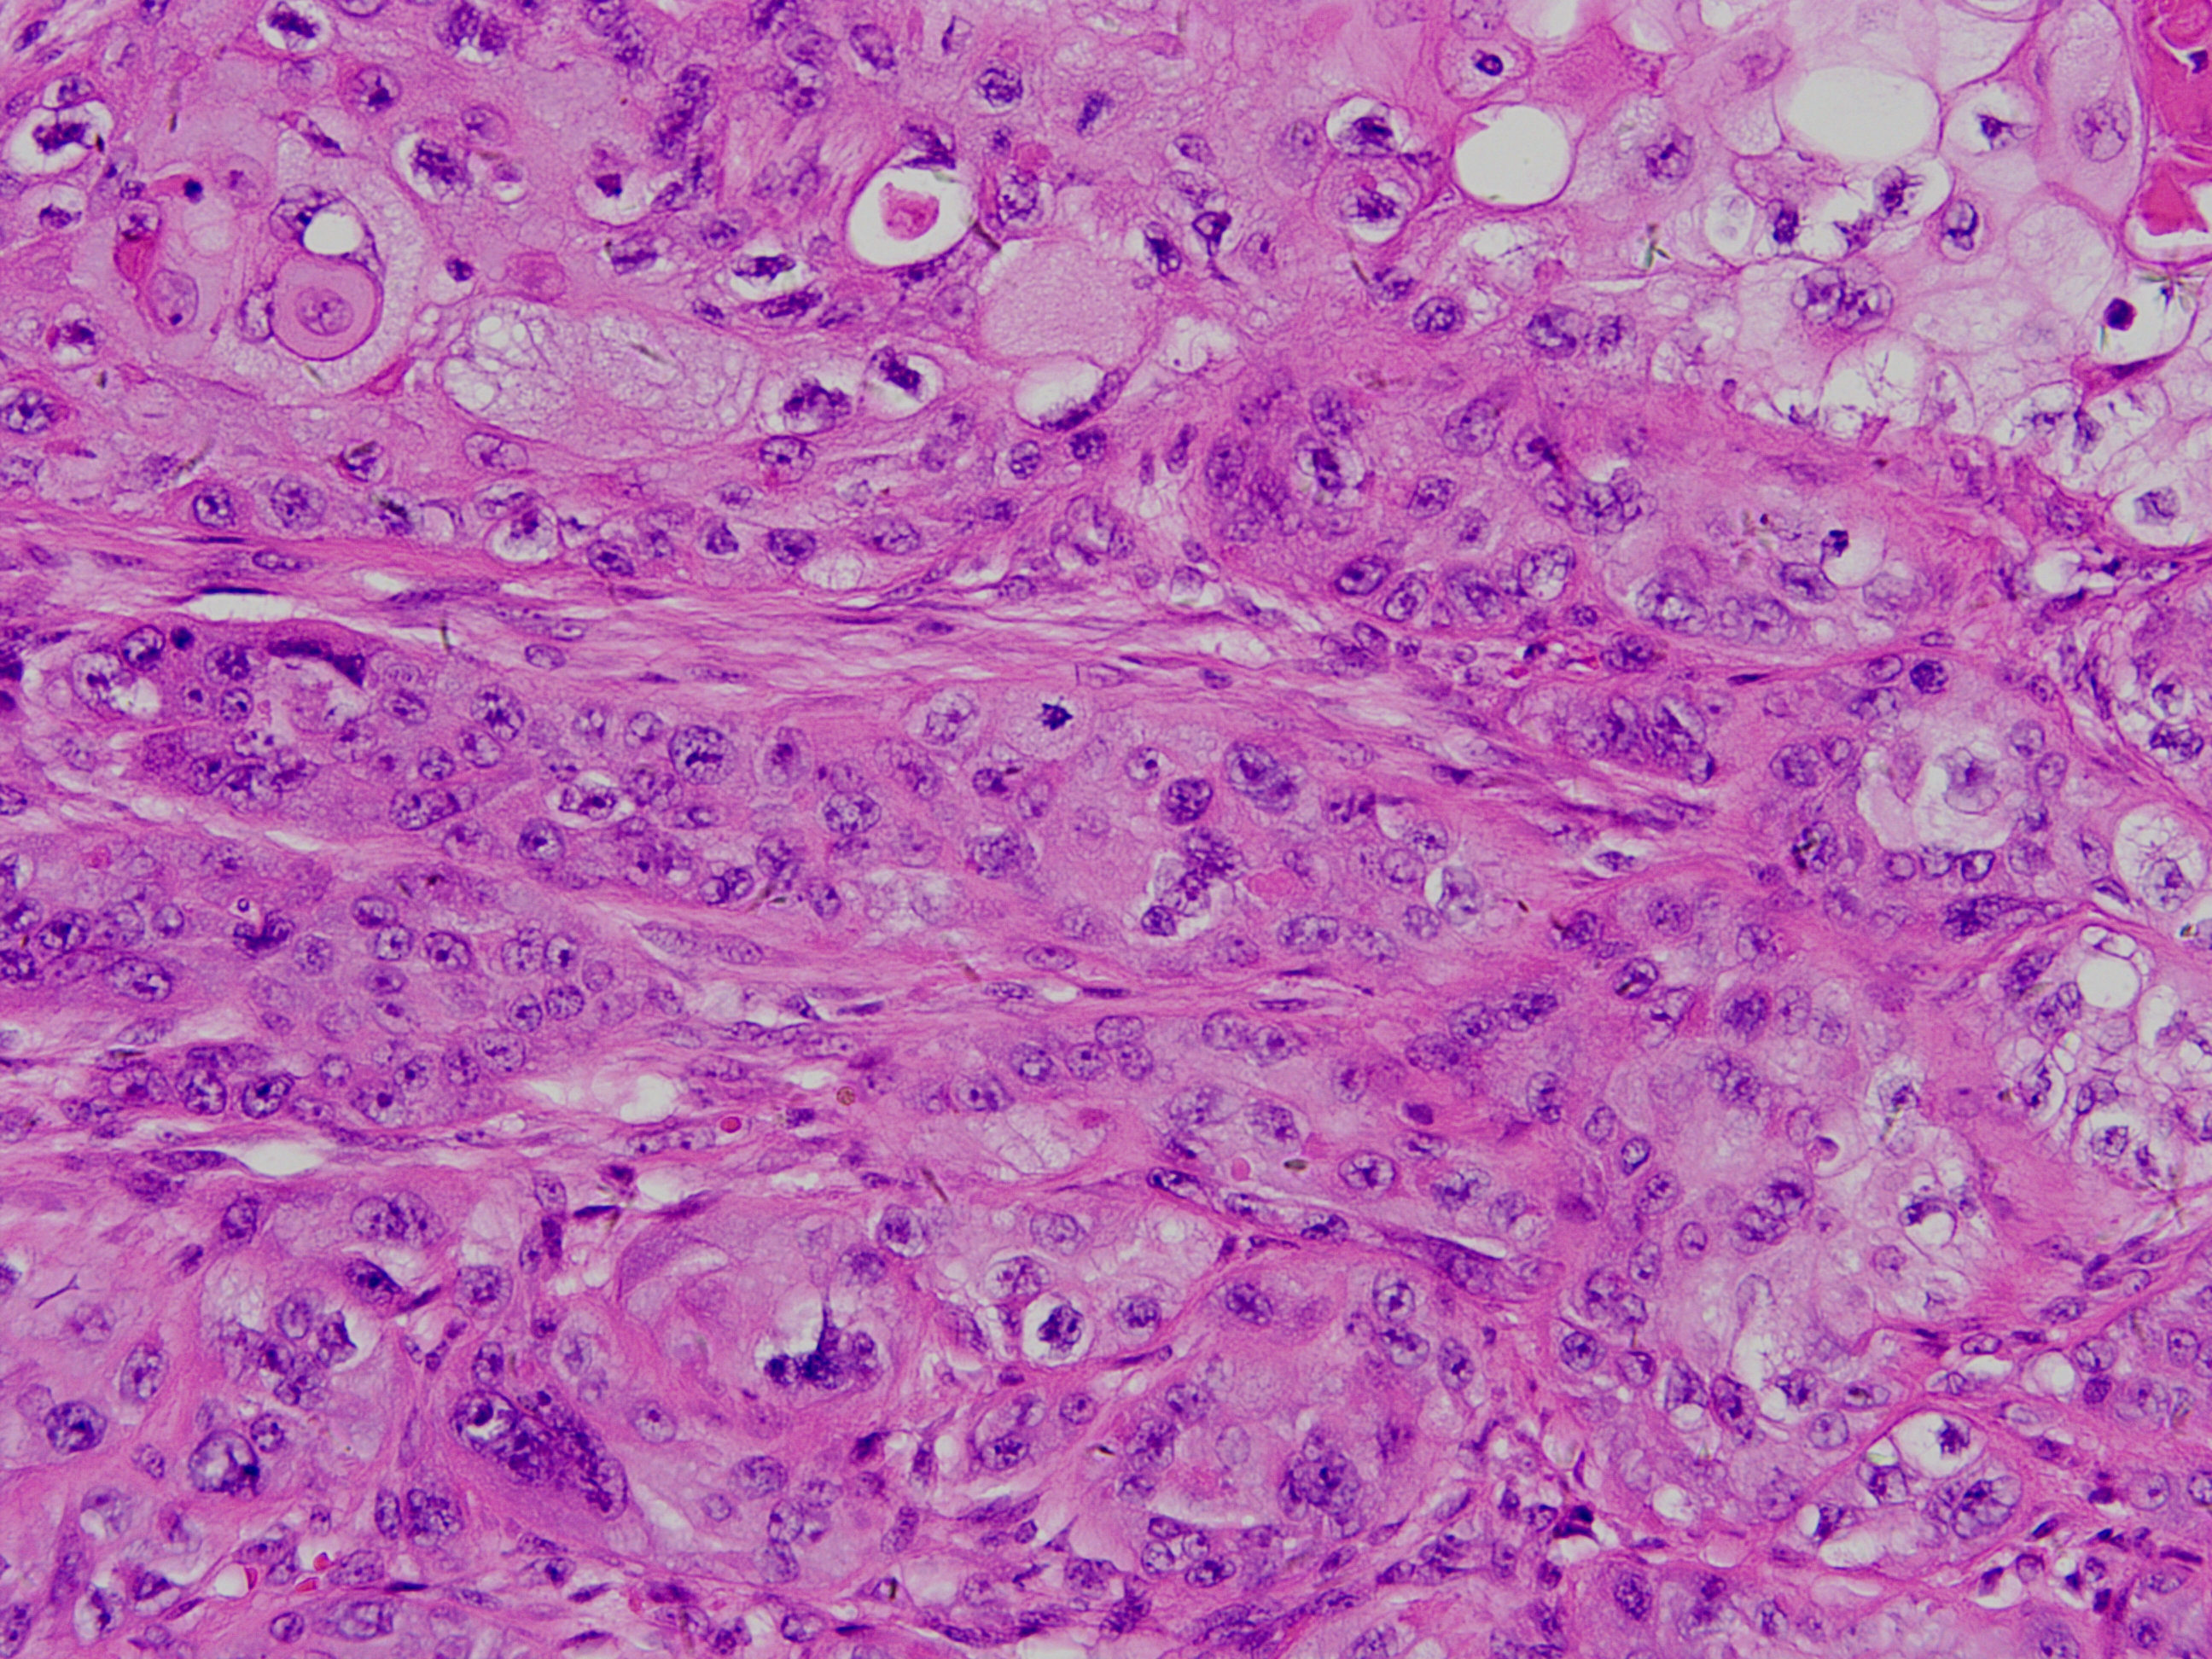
Image 1: H&E stain, total magnification 200×.
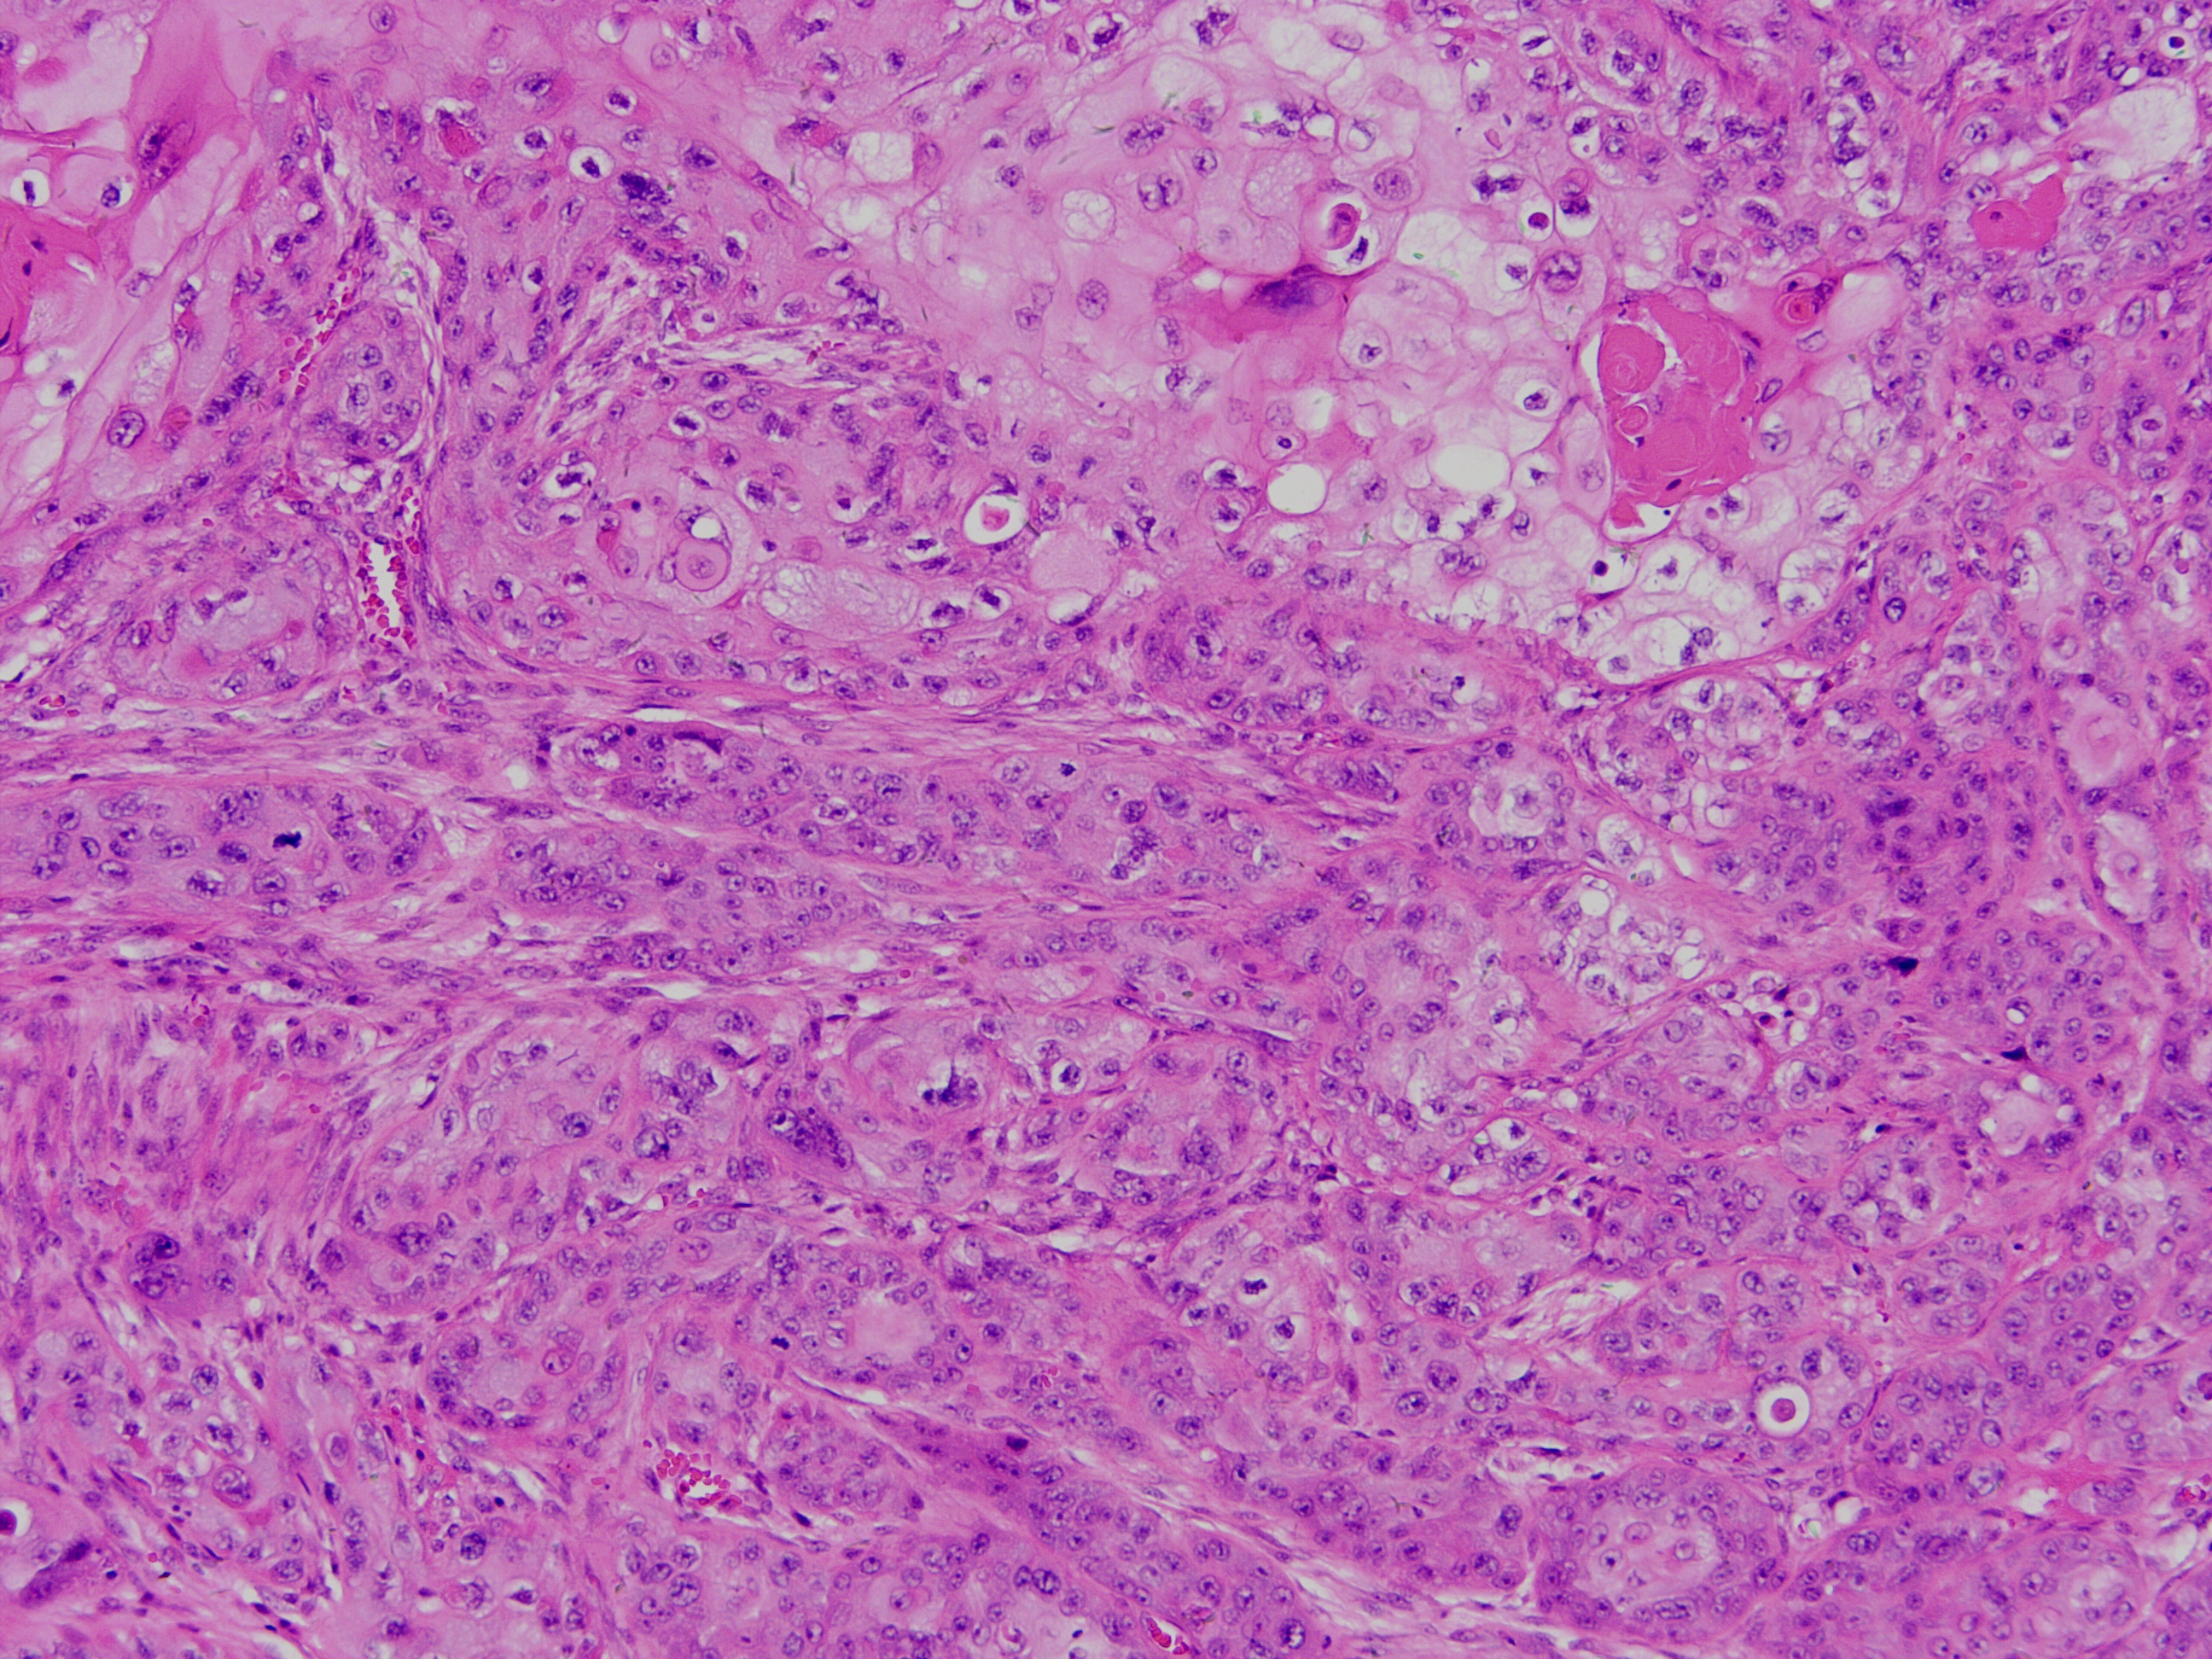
Image 2: H&E stain, total magnification 100×.
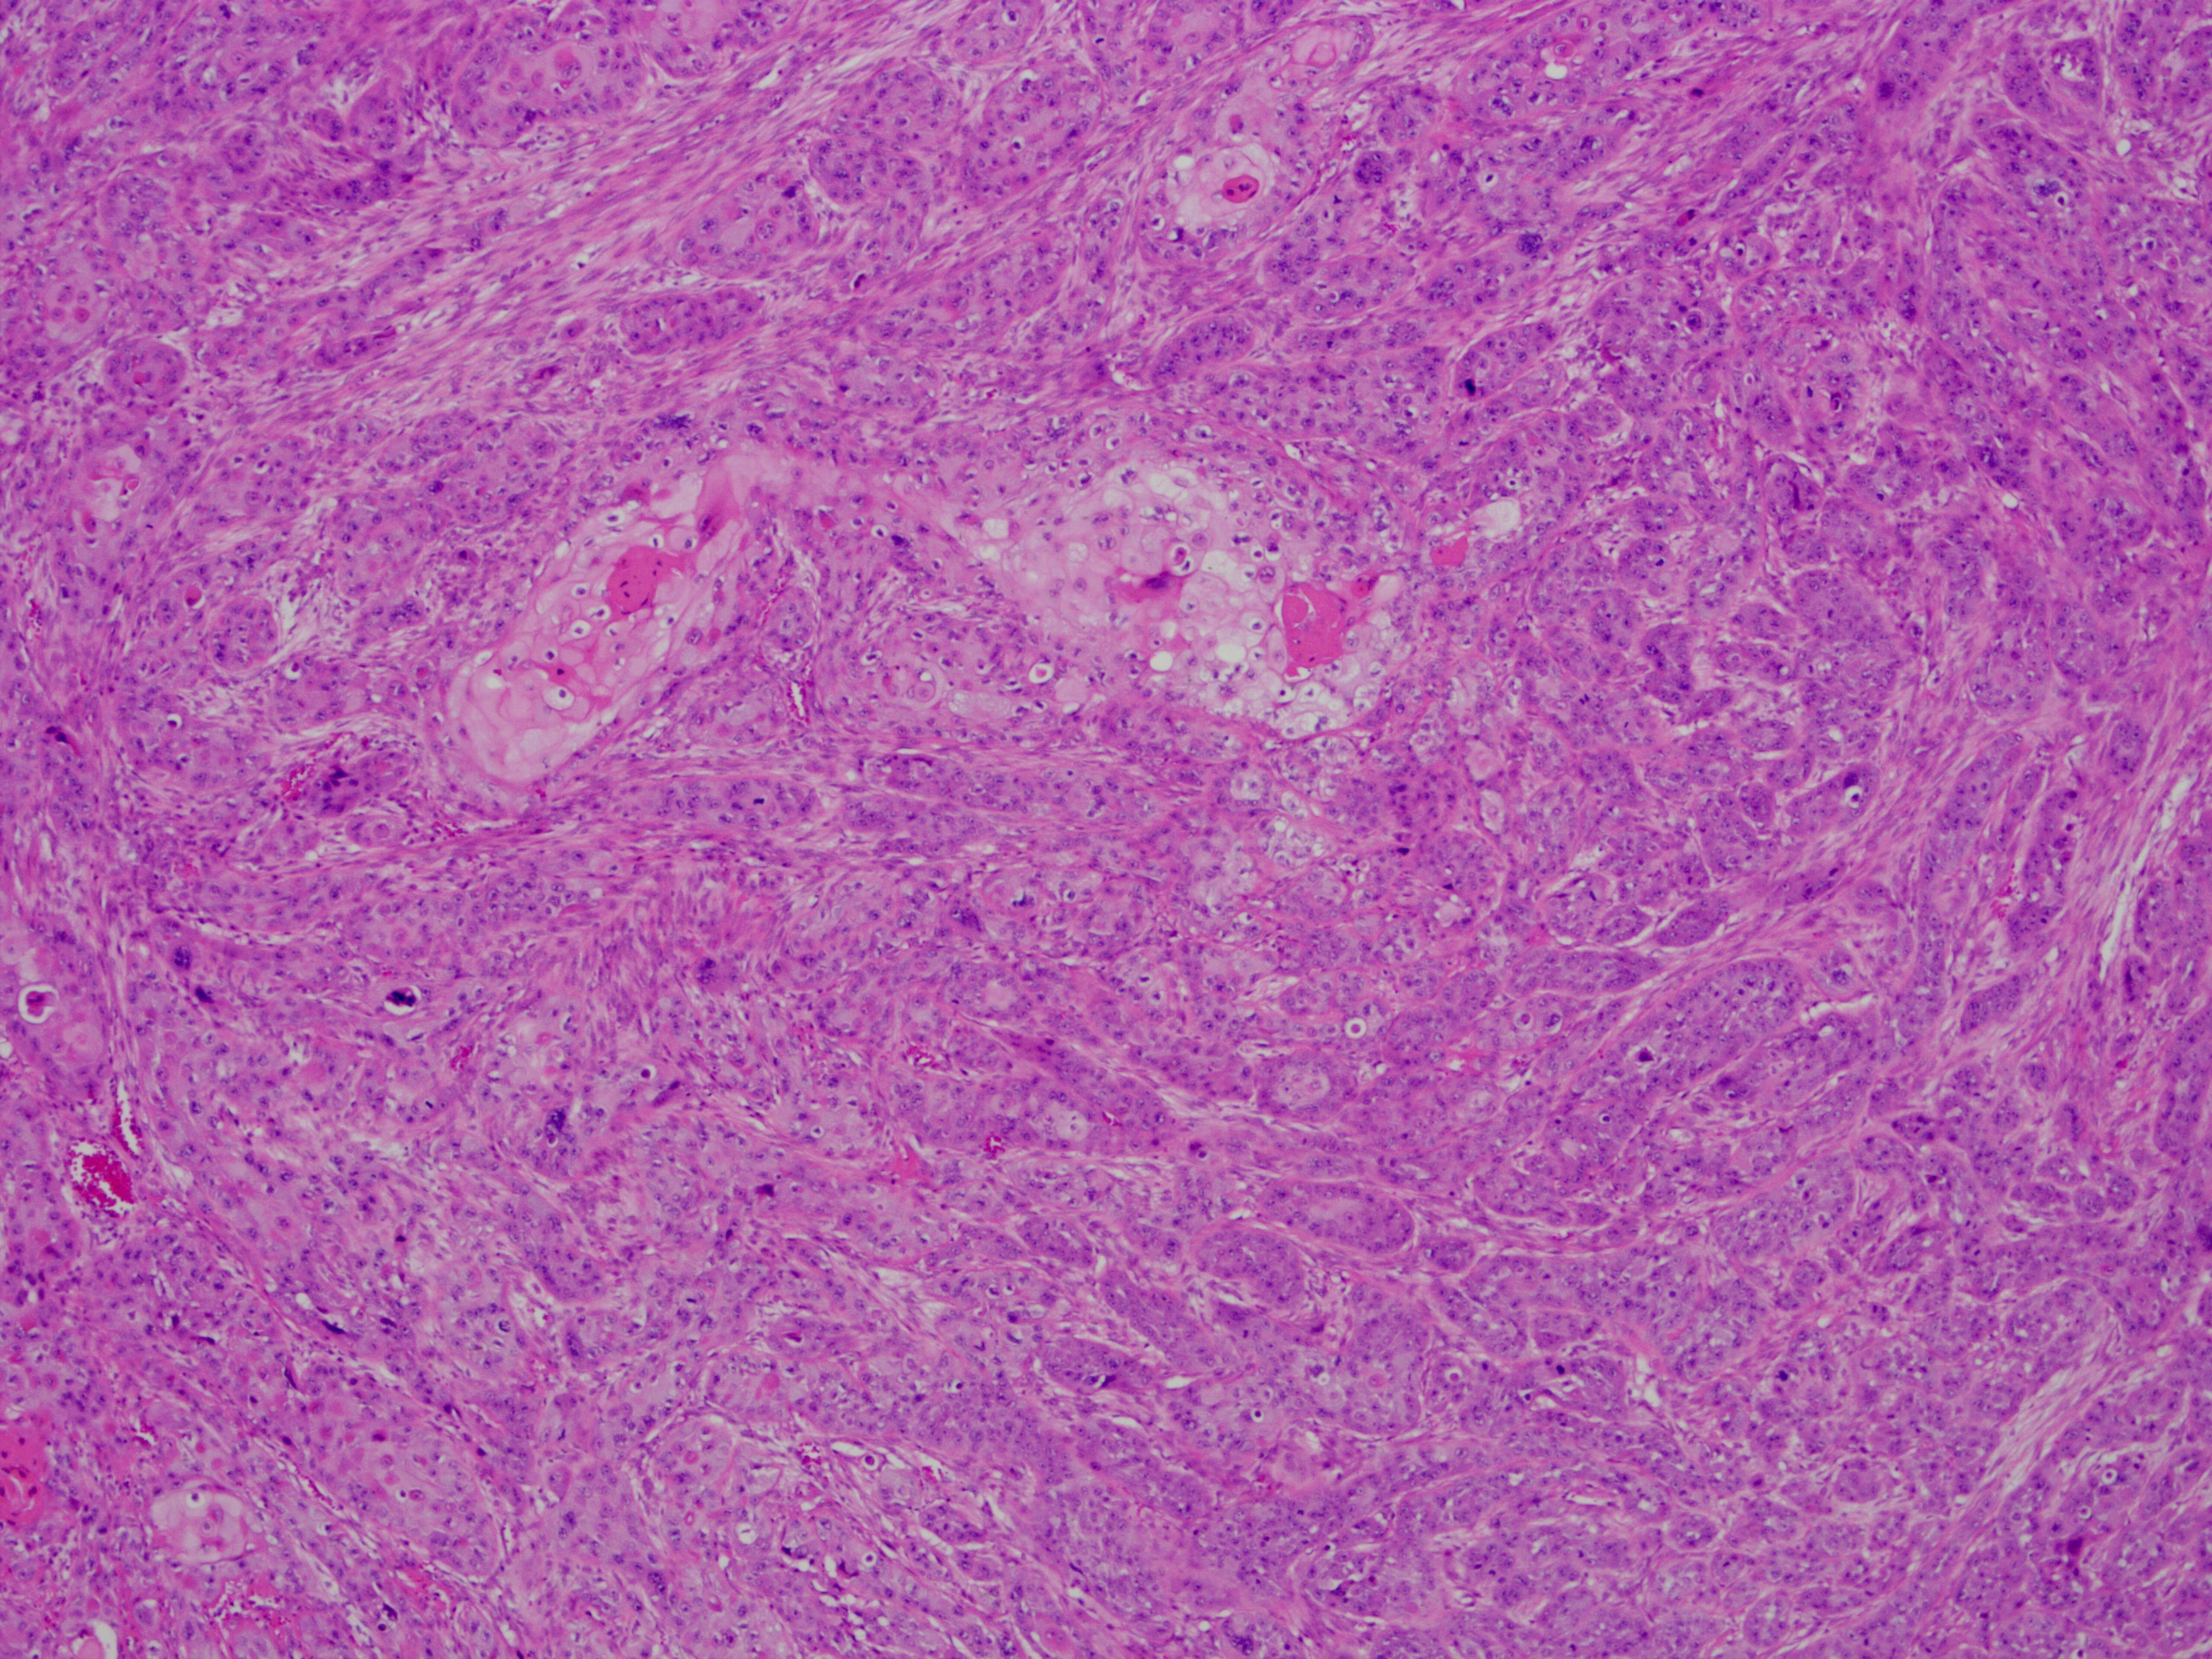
Image 3: H&E stain, total magnification 40×.
Histology of a lesion of the tongue (H&E). The pathologist photographed the central part of the tumor.
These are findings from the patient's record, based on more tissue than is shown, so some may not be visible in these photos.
The diagnosis is moderately differentiated squamous cell carcinoma (G2). The record also documents perineural invasion. The record does not list vascular invasion or metastasis to head and neck lymph nodes. The resection margin was clear of tumor.